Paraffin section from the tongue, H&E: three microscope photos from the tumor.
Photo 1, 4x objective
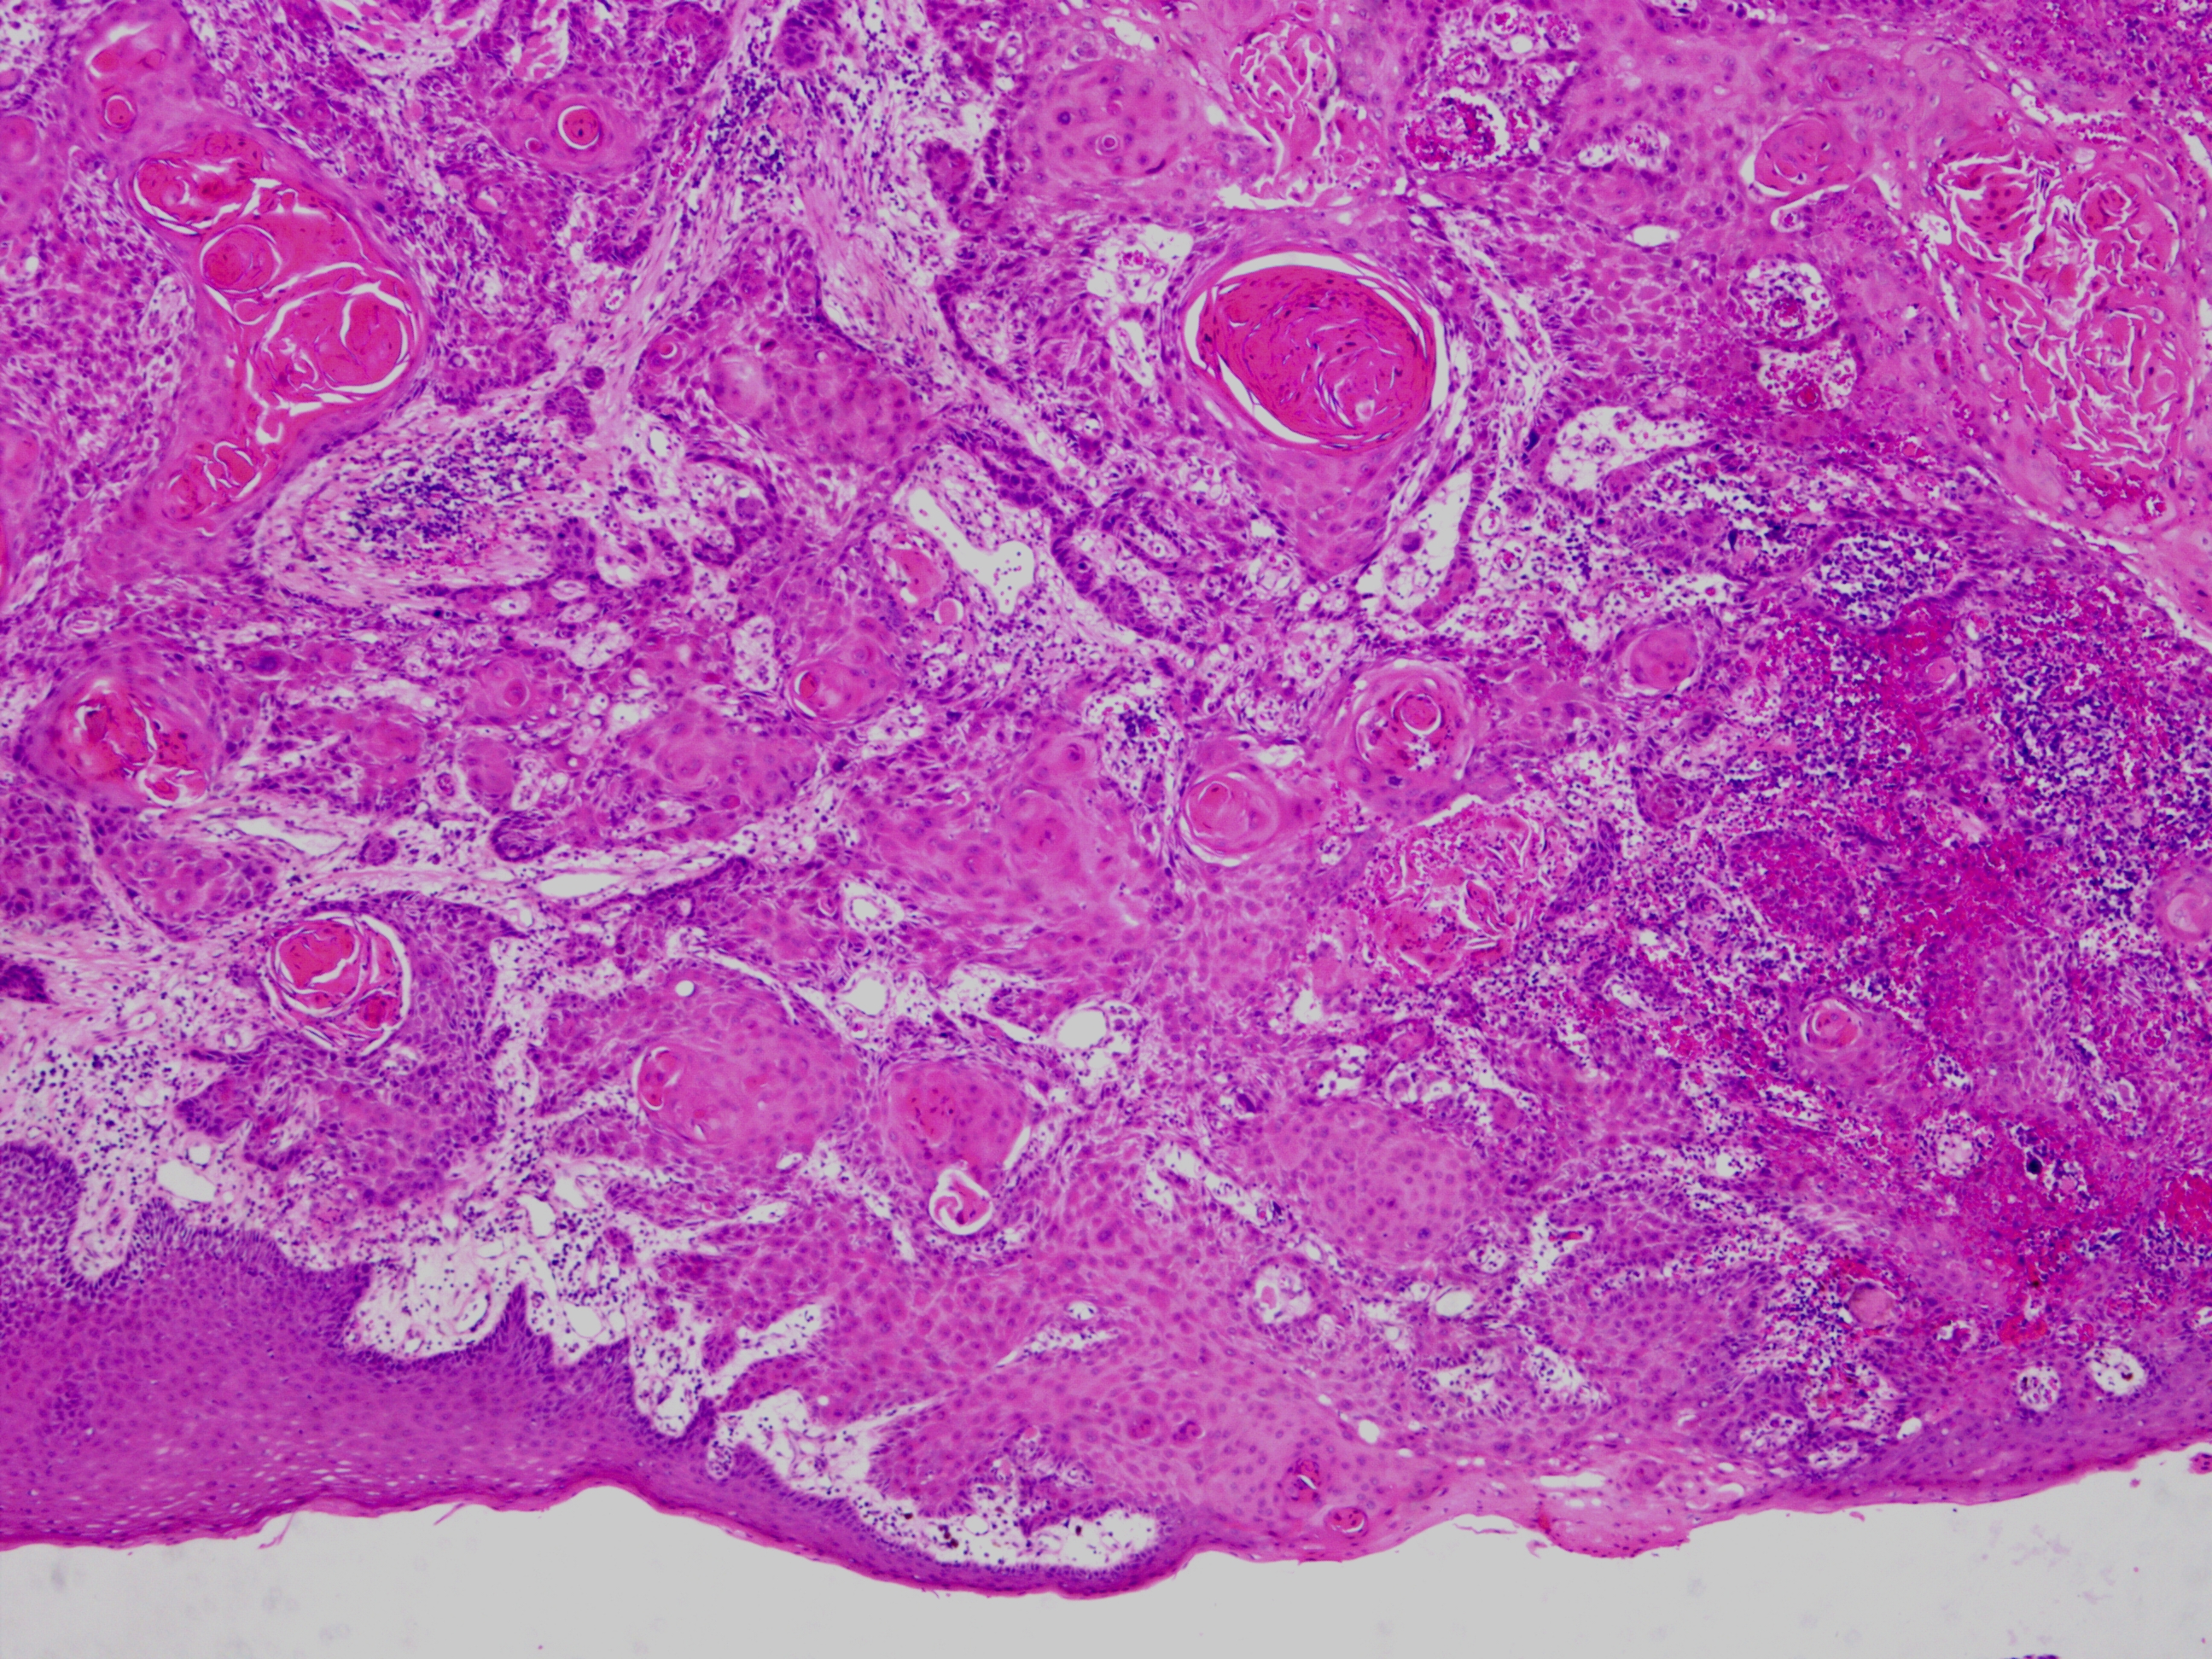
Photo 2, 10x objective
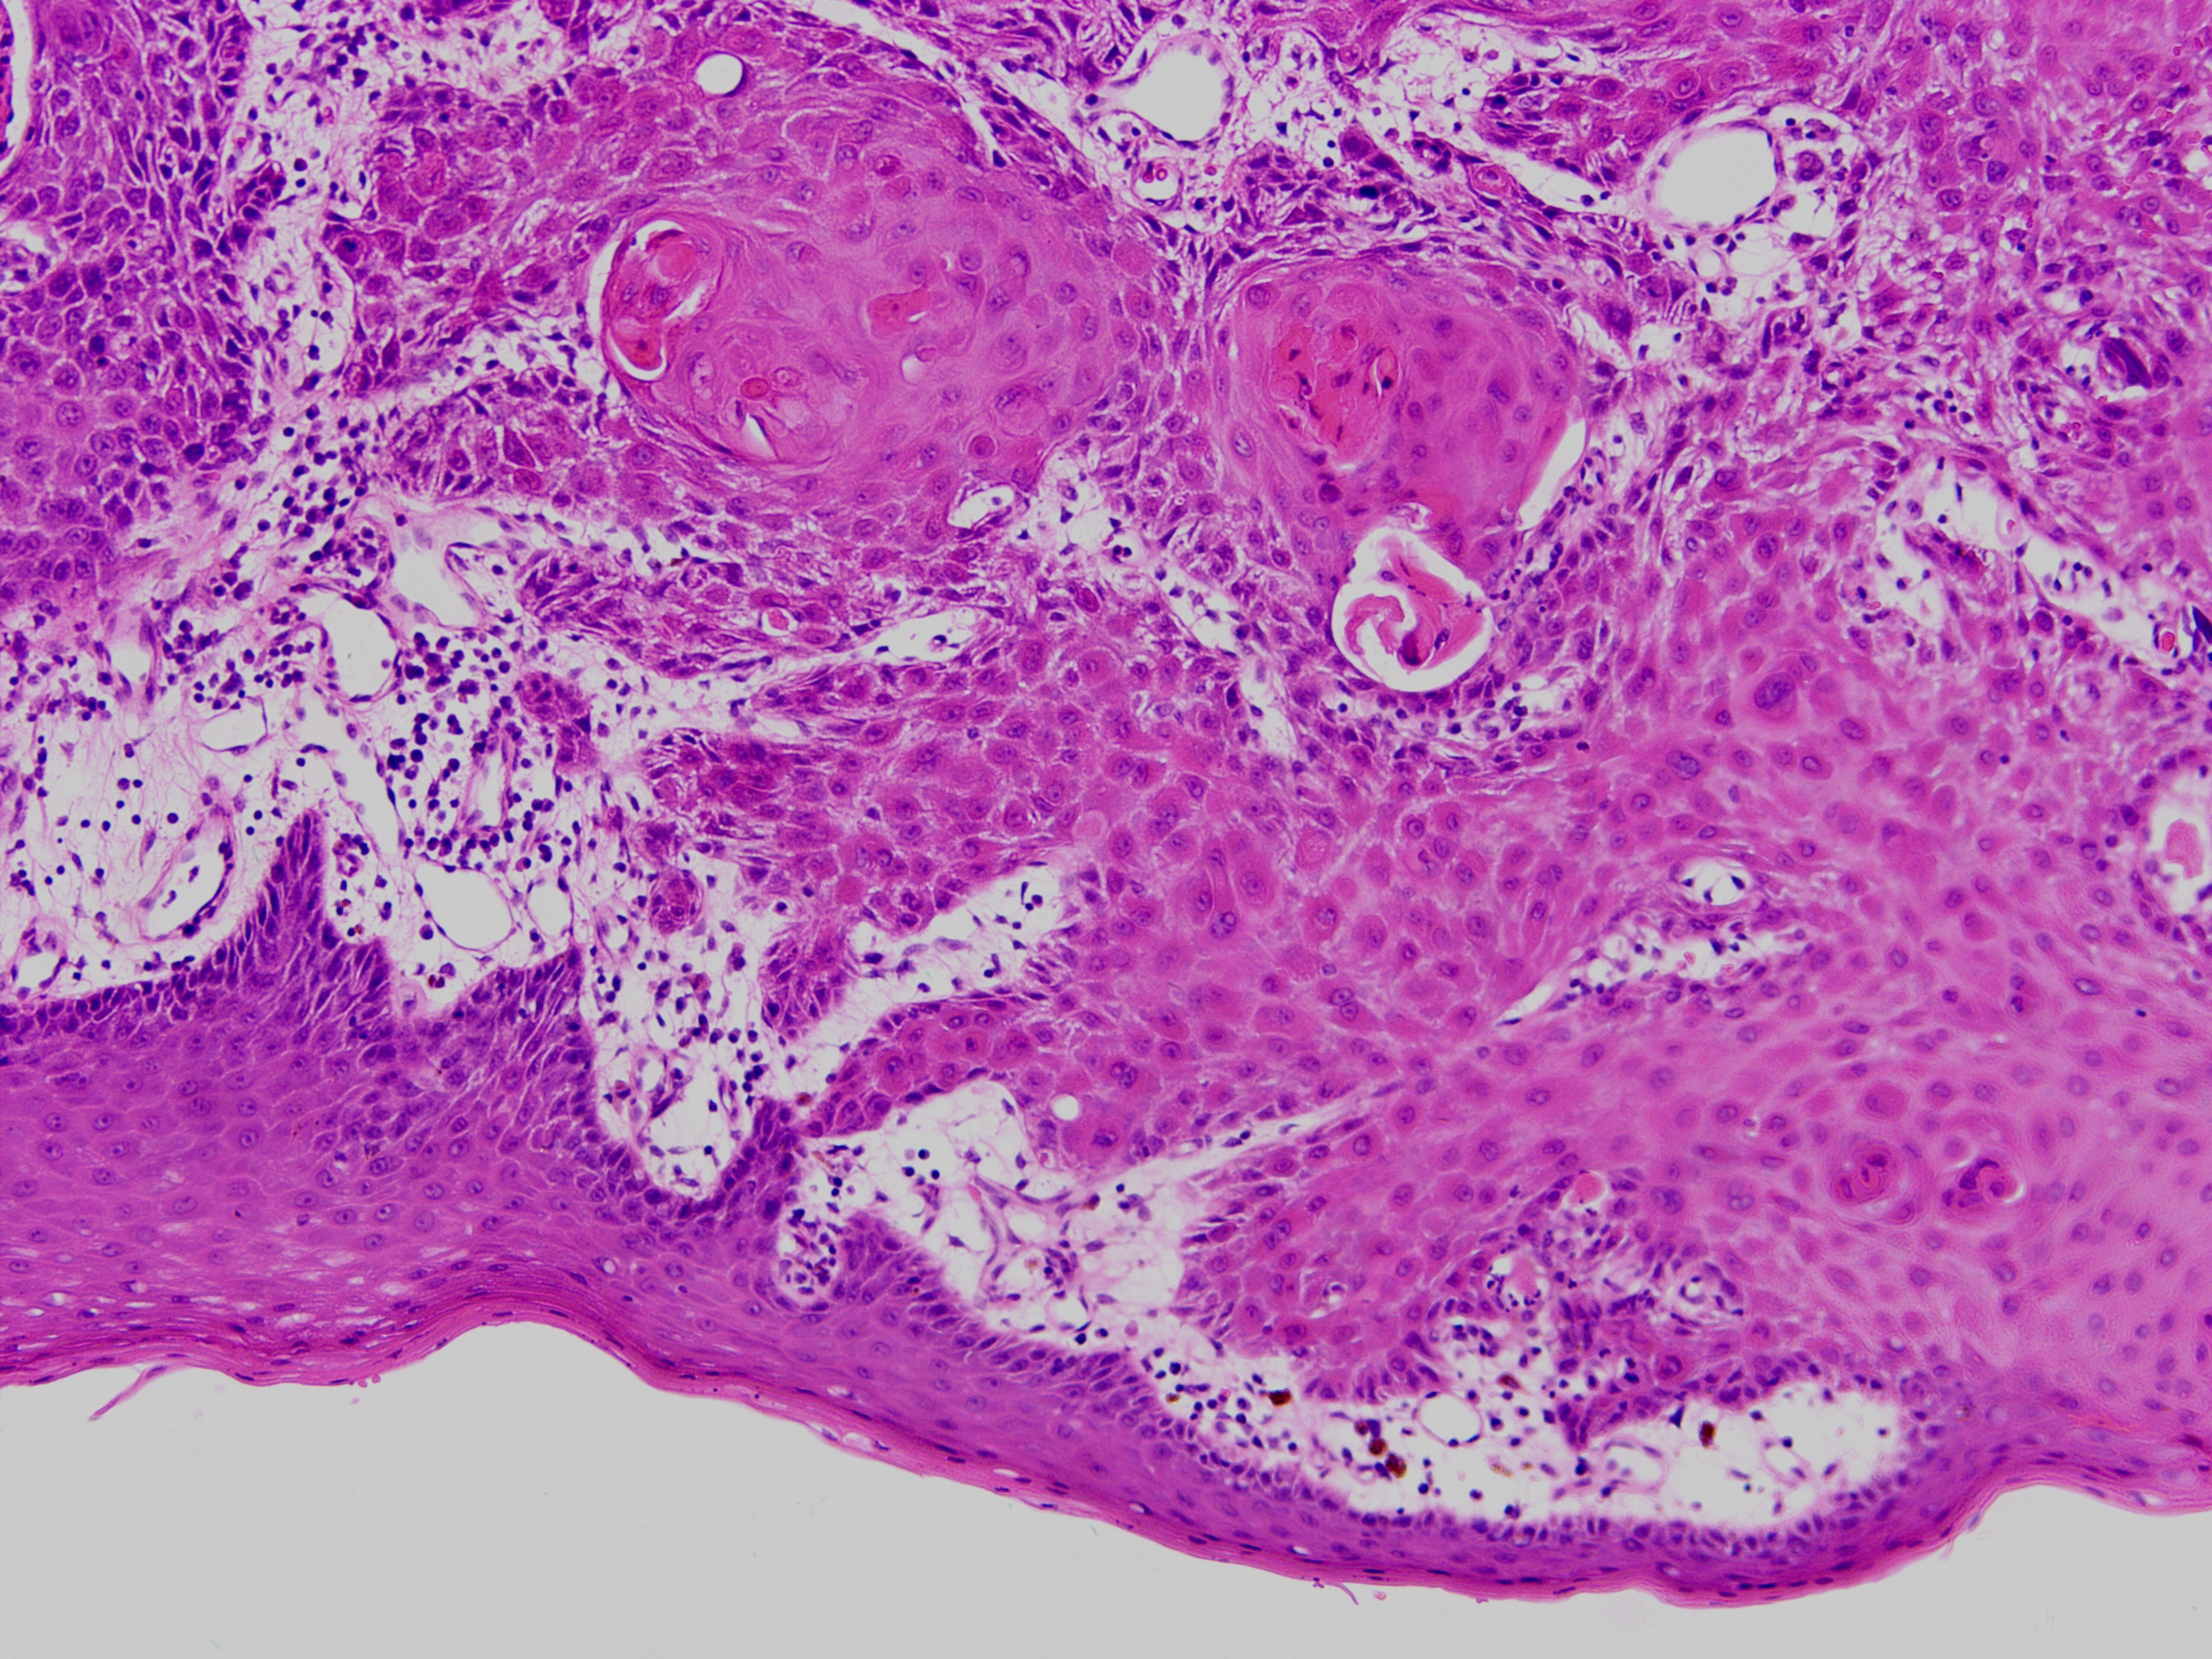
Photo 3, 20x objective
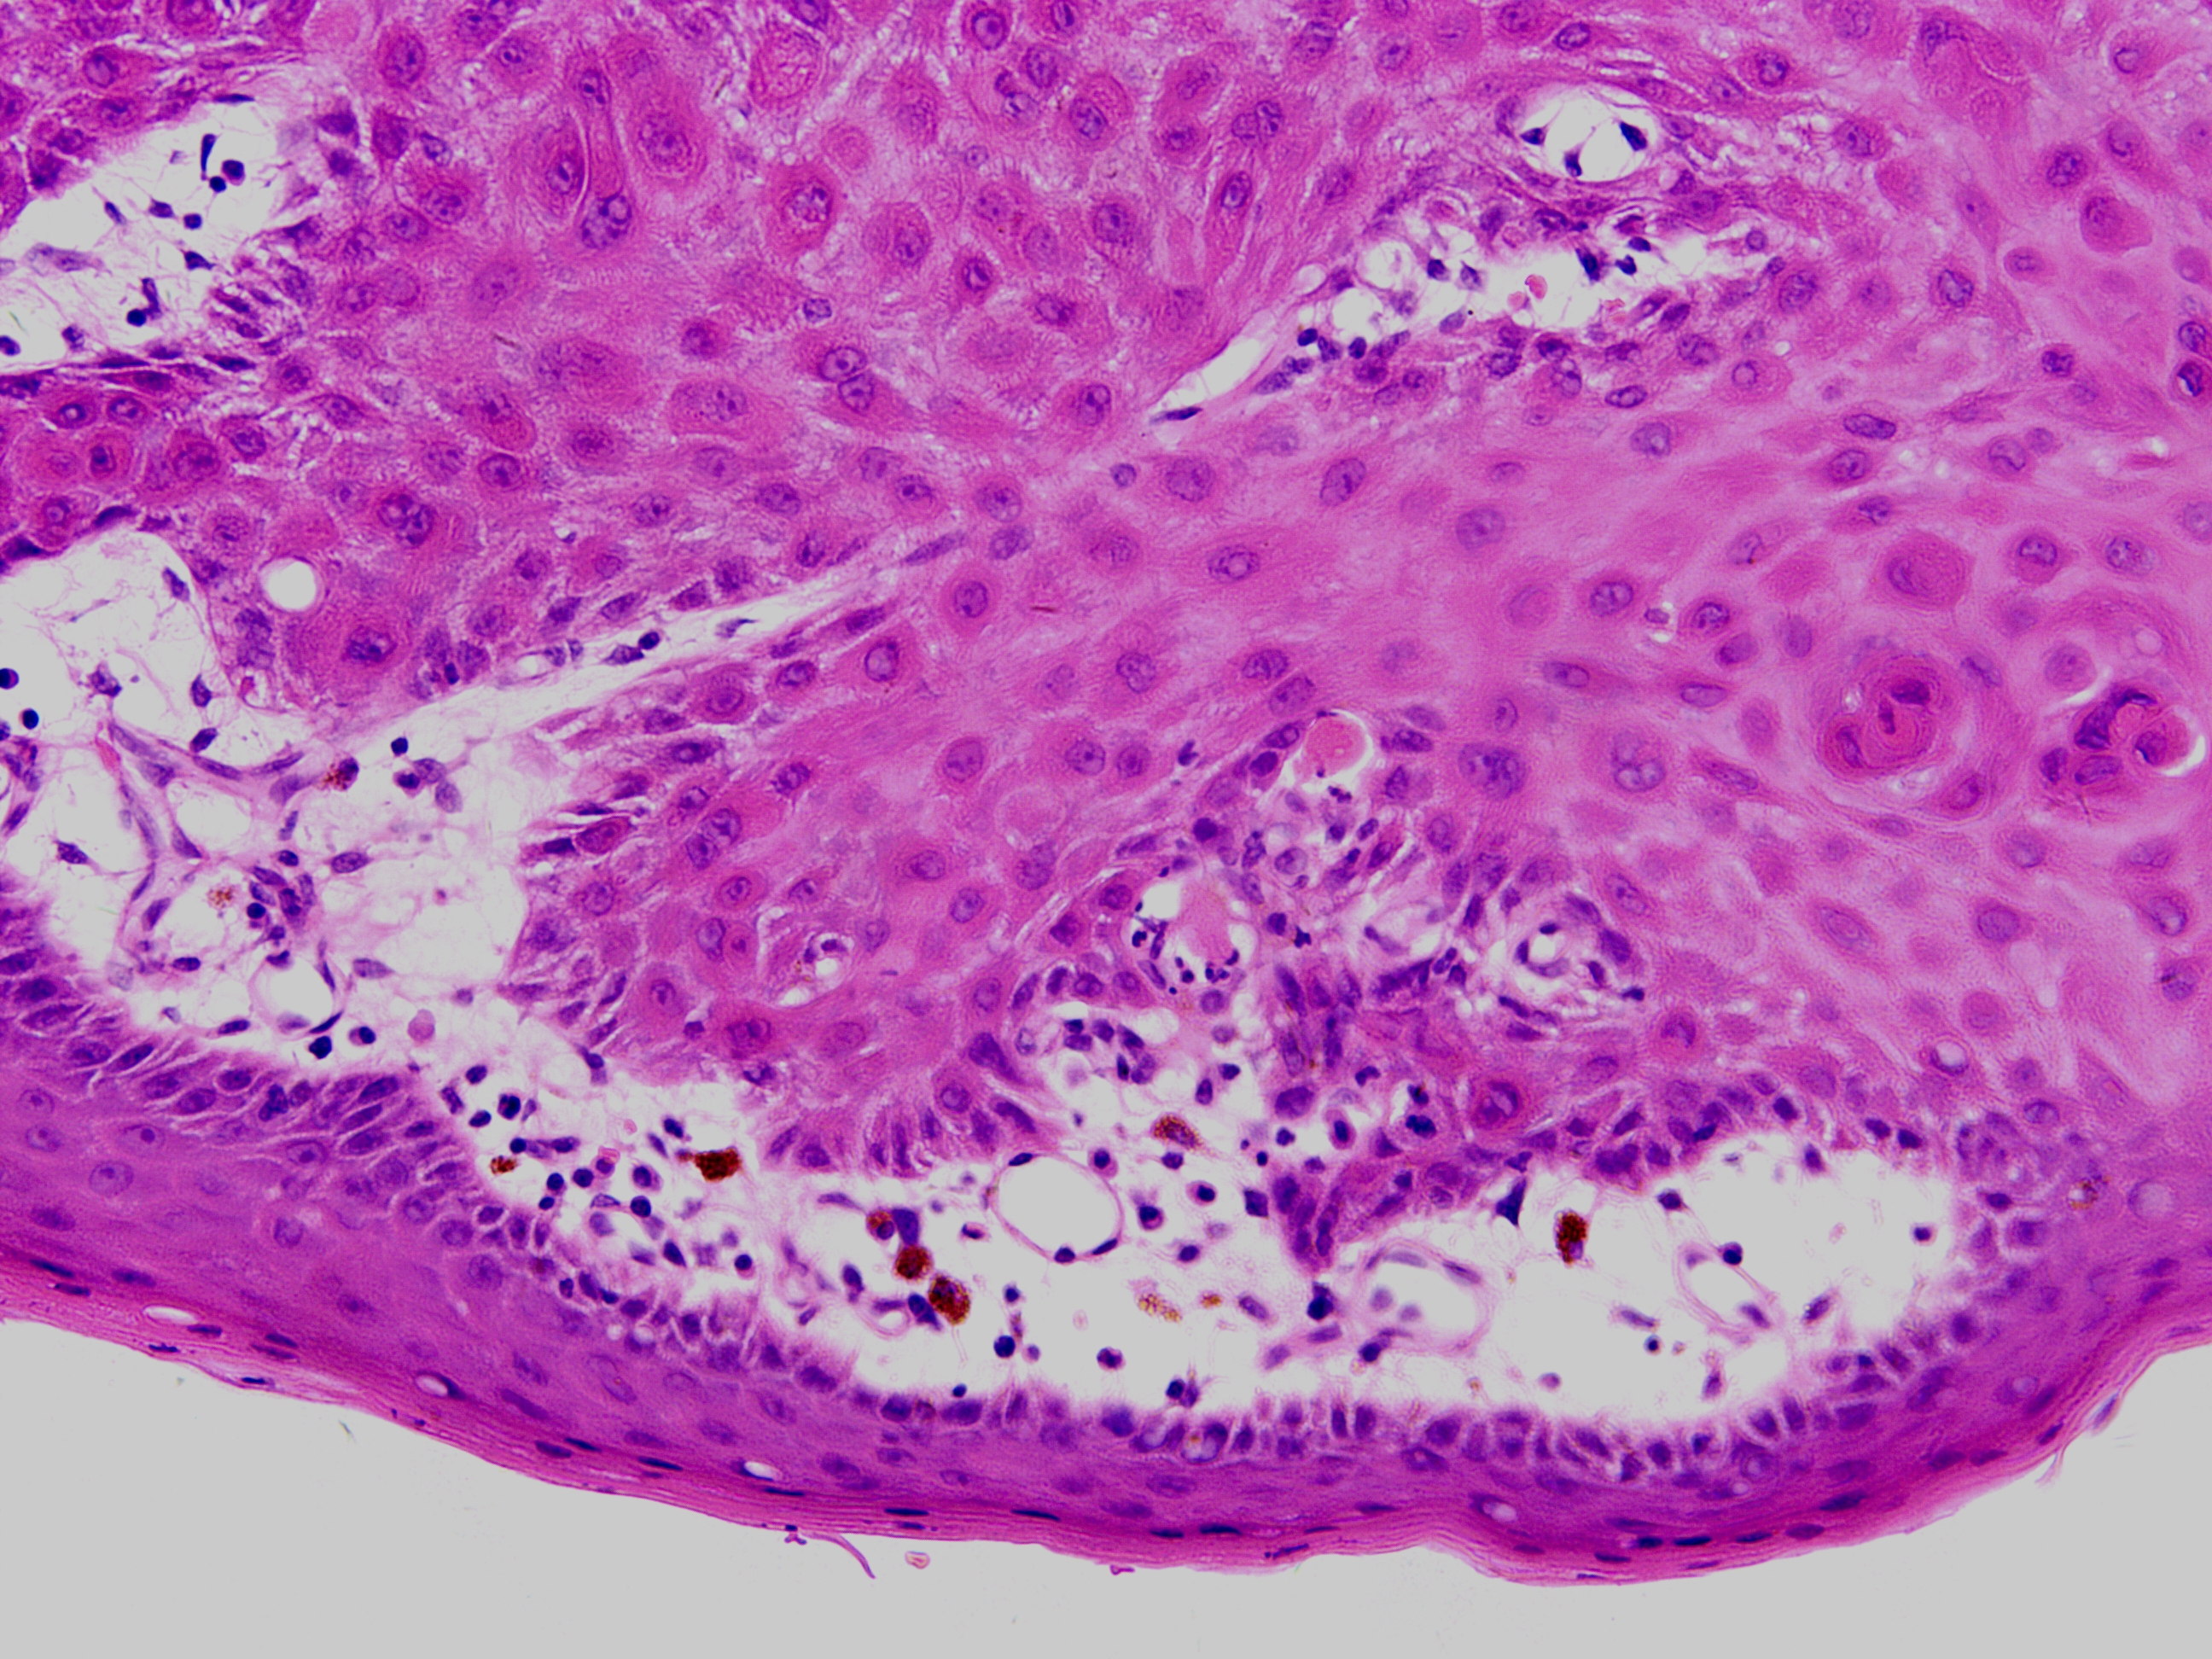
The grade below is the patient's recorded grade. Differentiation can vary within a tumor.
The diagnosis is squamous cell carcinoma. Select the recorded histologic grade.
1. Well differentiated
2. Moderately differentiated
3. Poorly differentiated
Answer: 2. Moderately differentiated.